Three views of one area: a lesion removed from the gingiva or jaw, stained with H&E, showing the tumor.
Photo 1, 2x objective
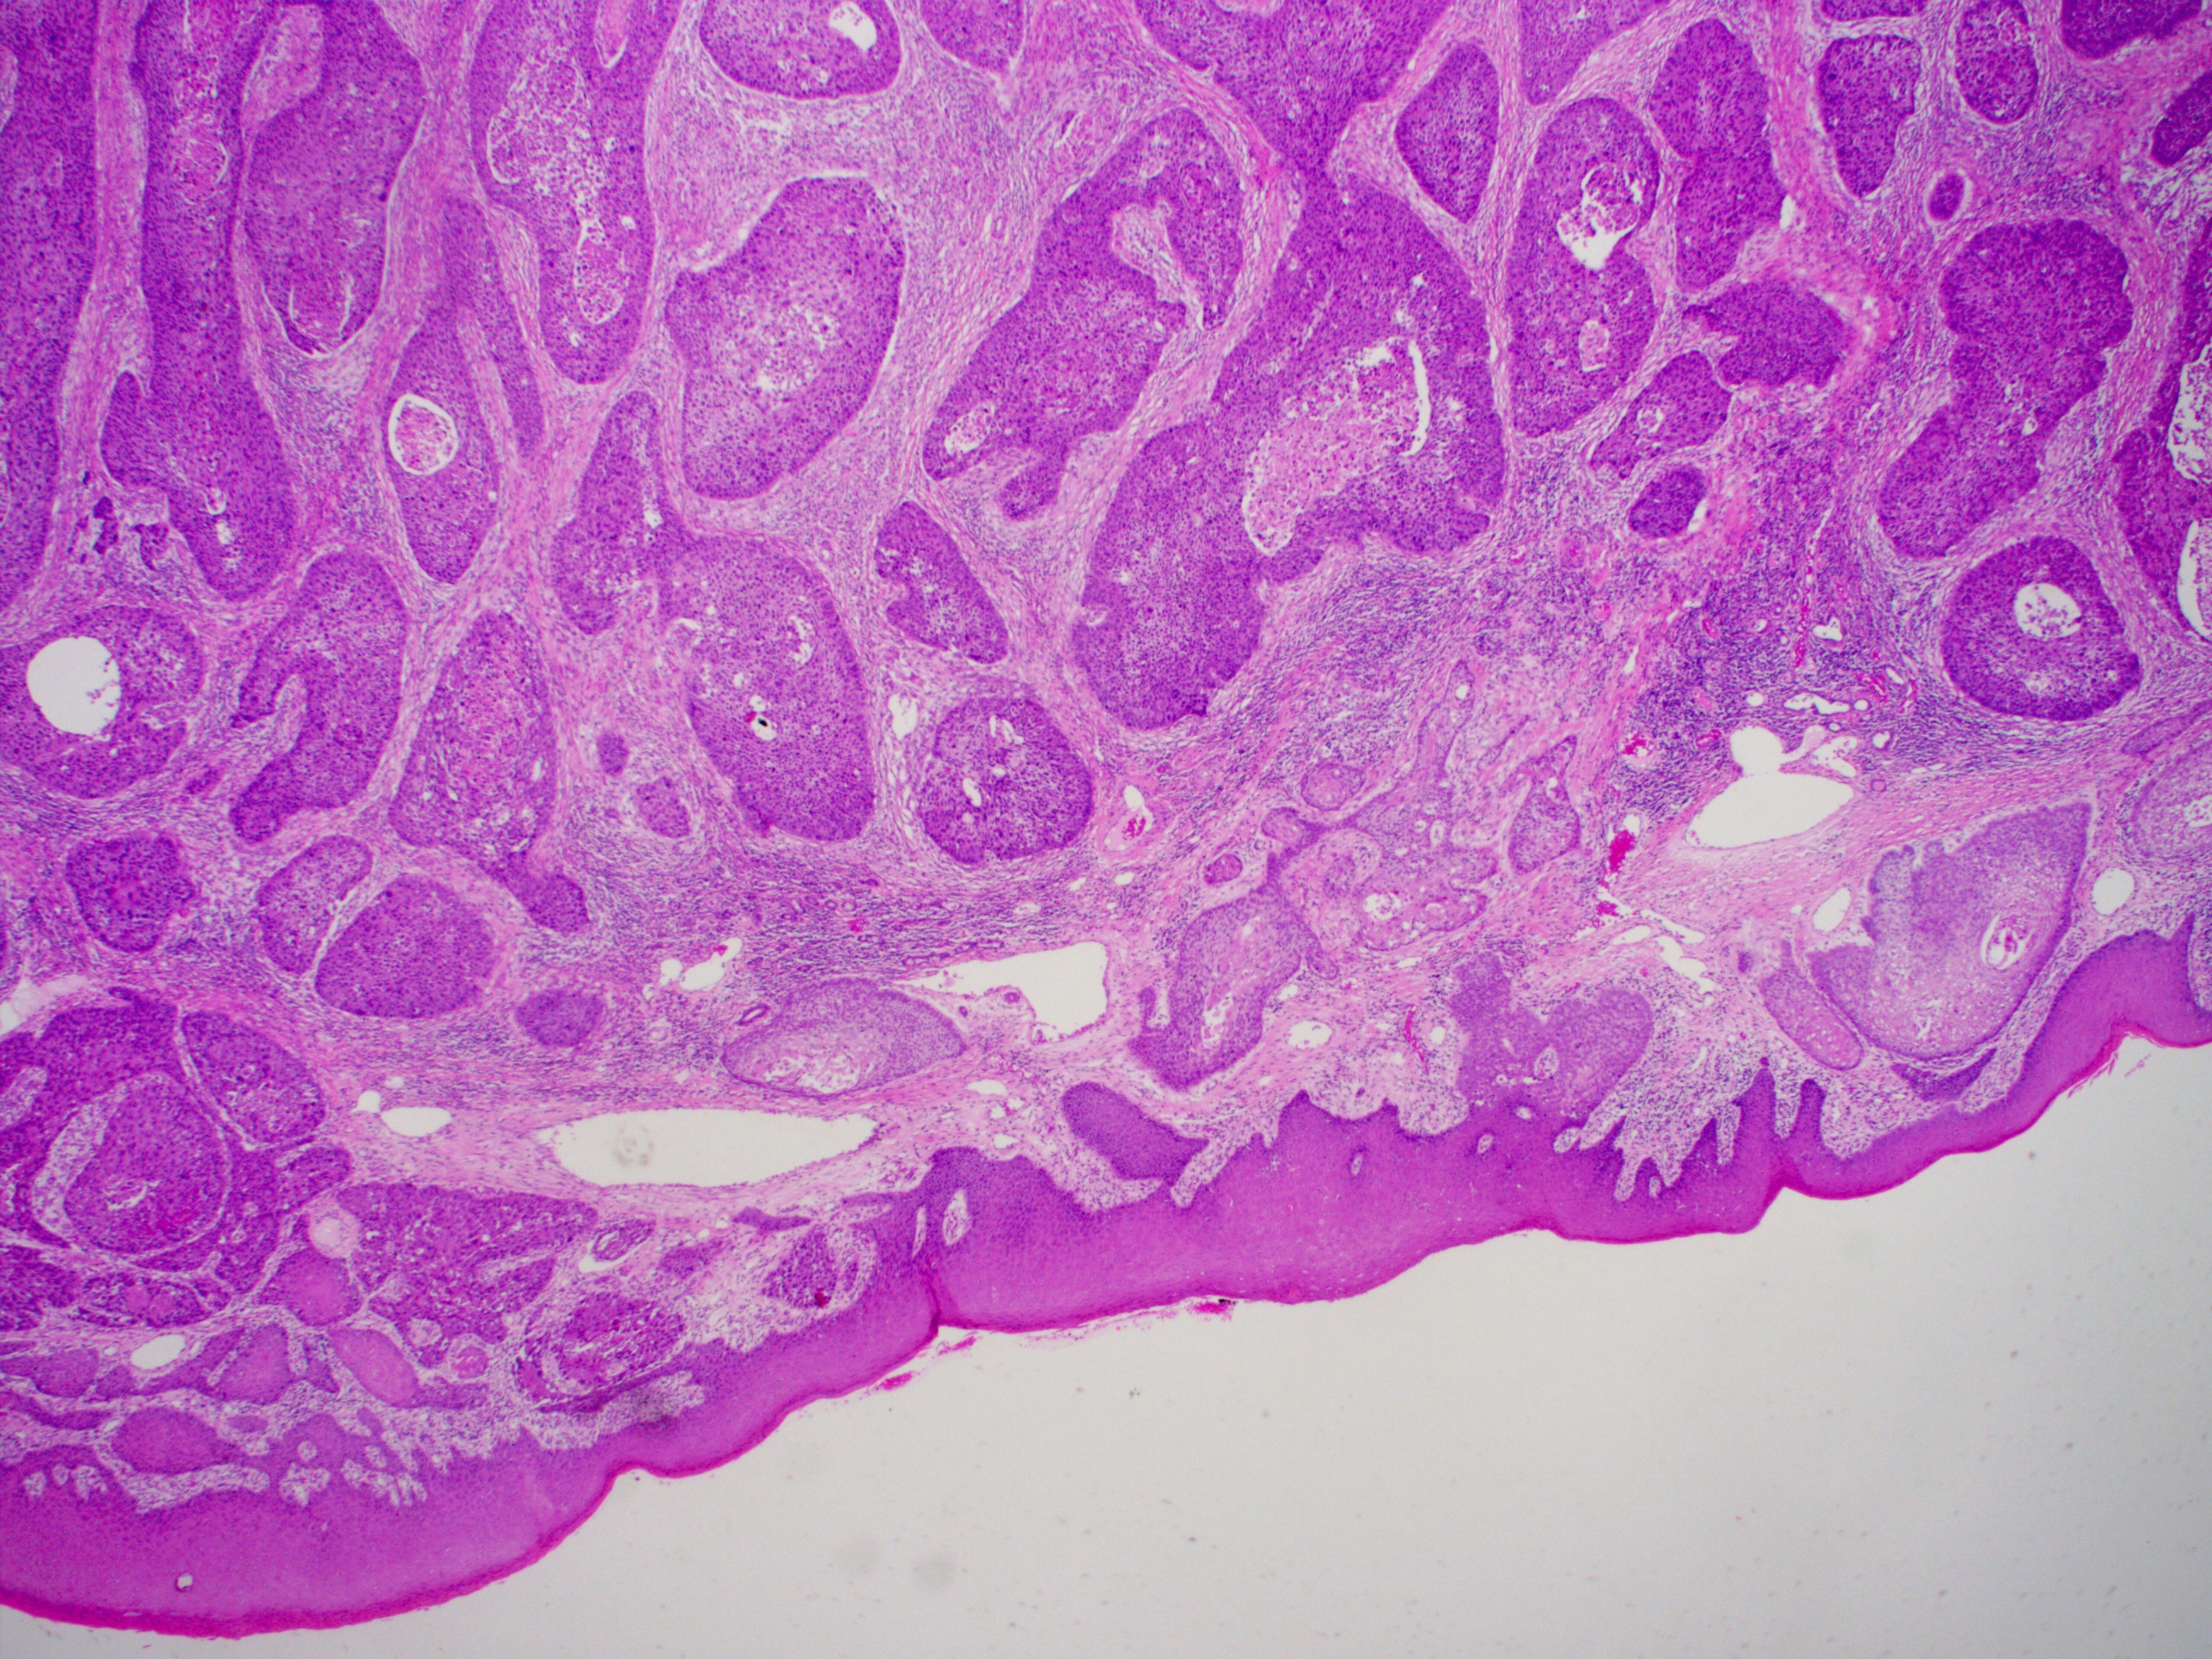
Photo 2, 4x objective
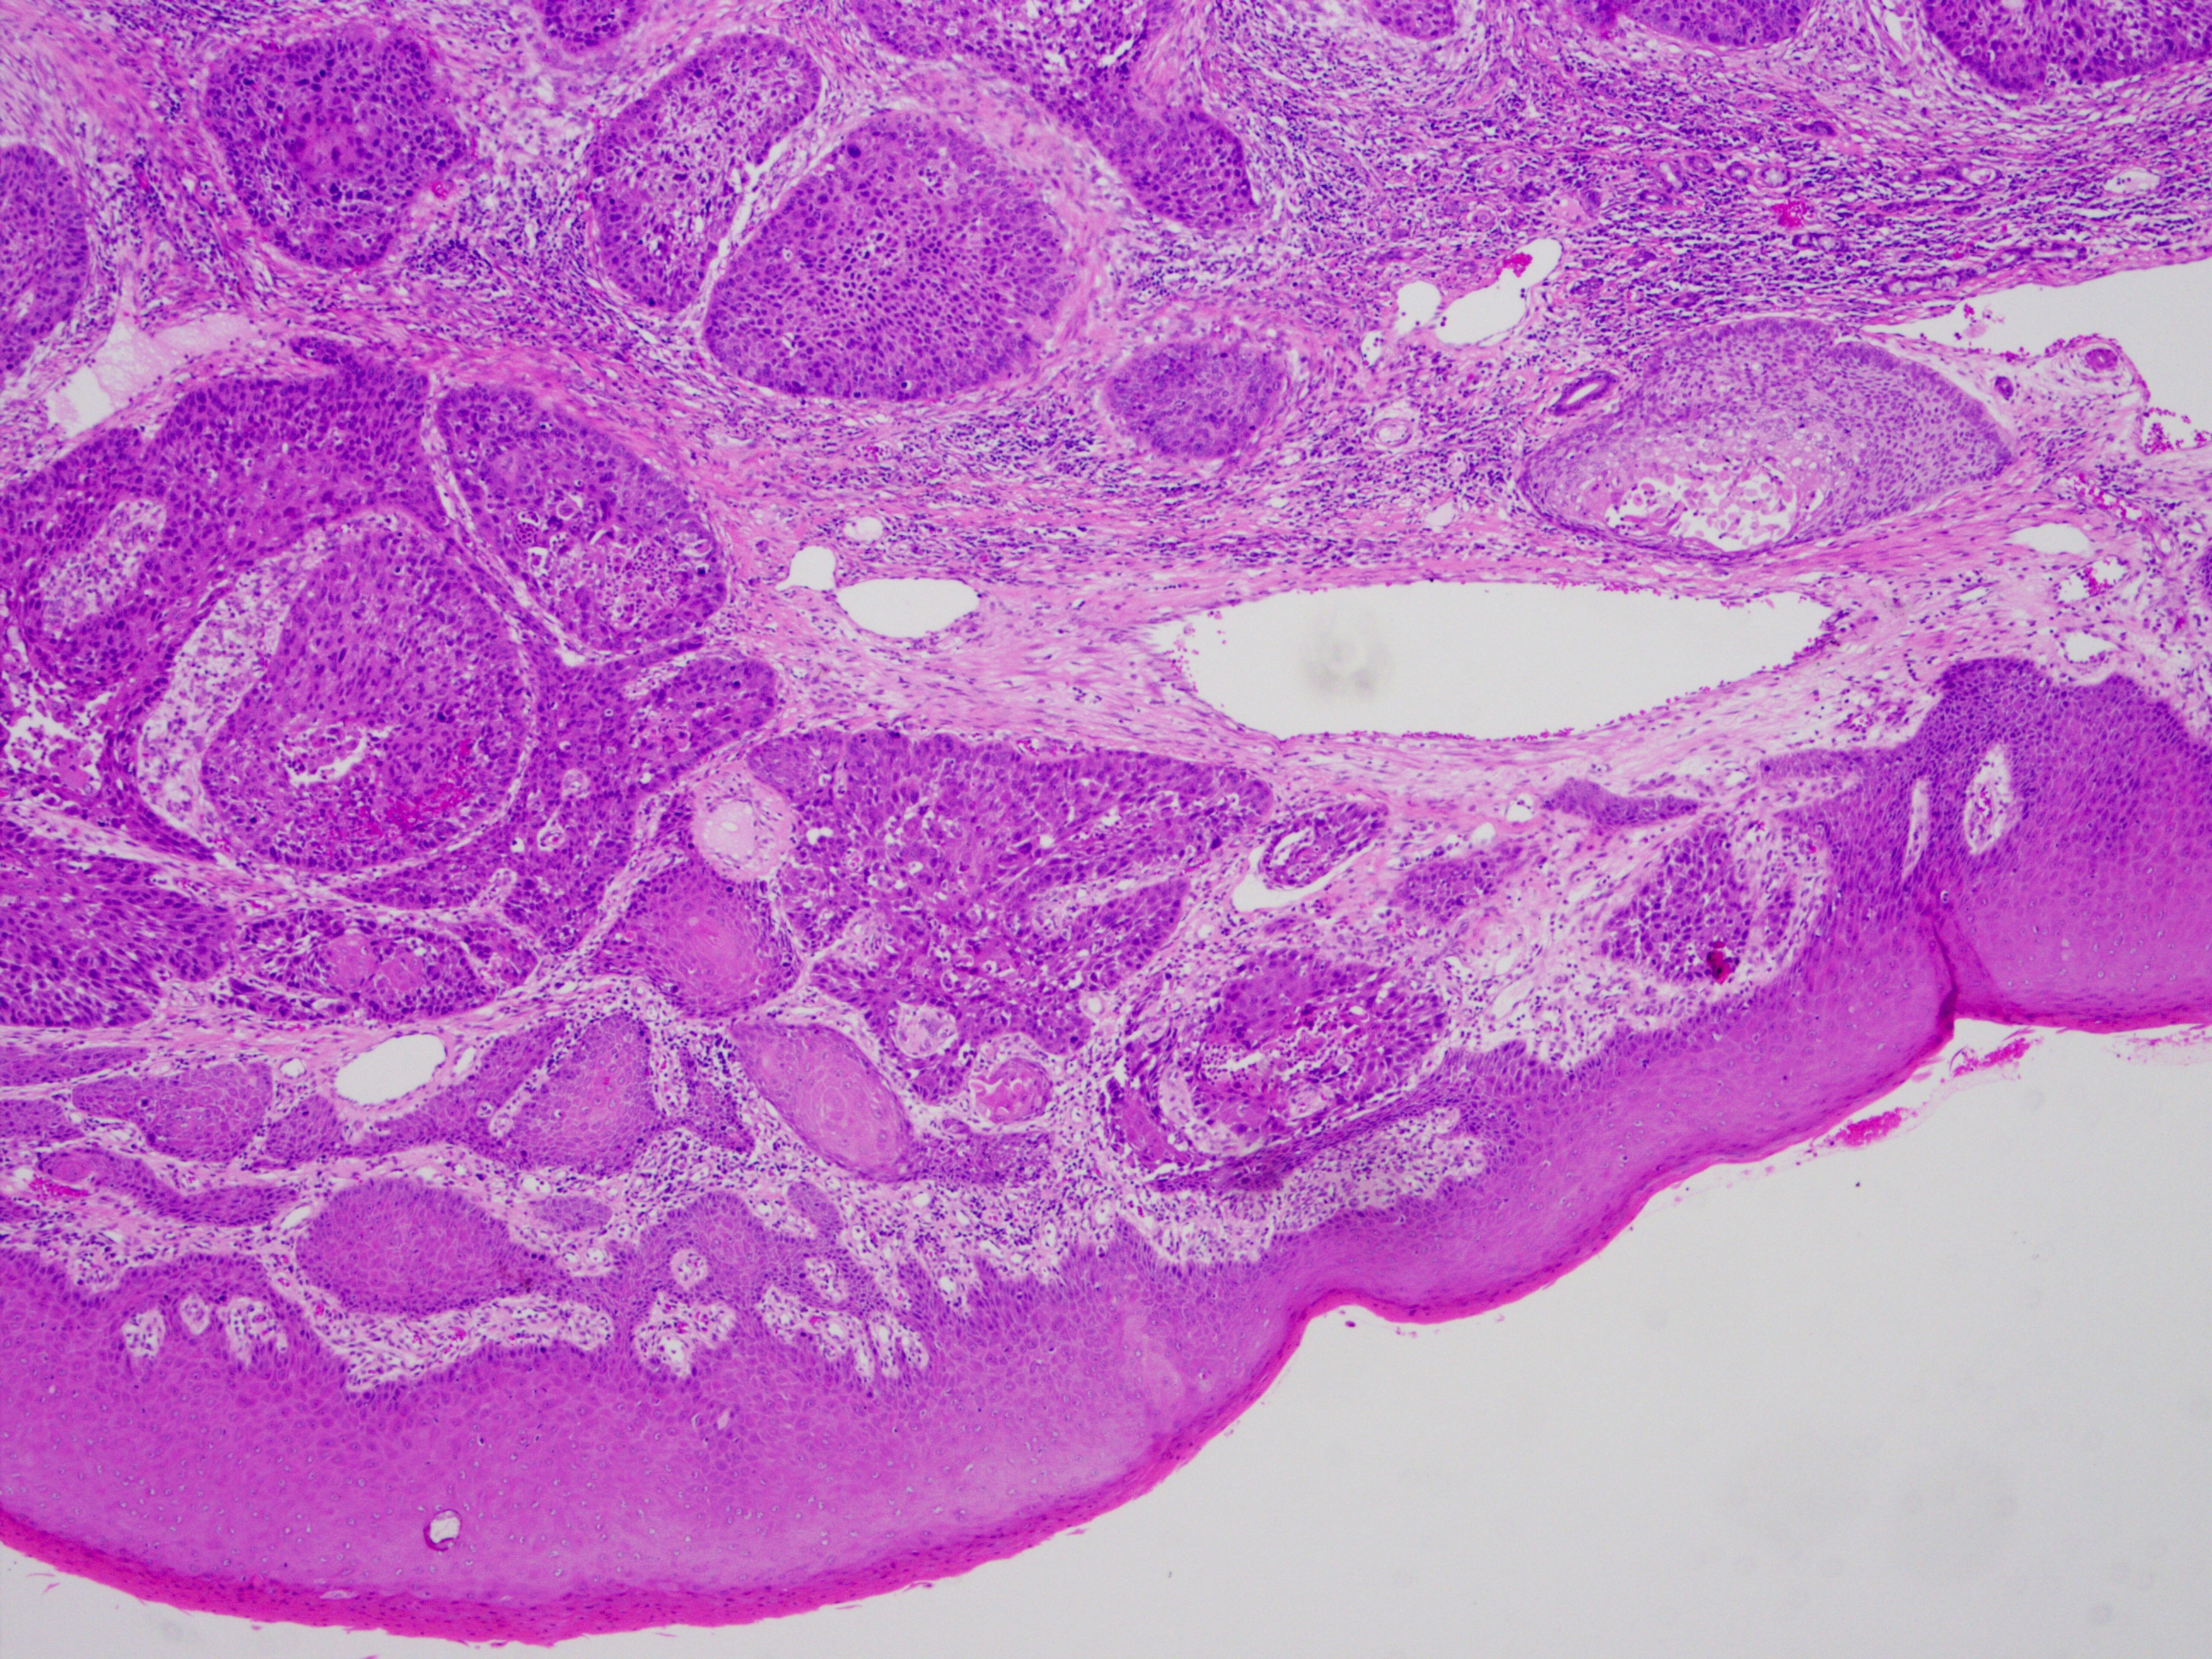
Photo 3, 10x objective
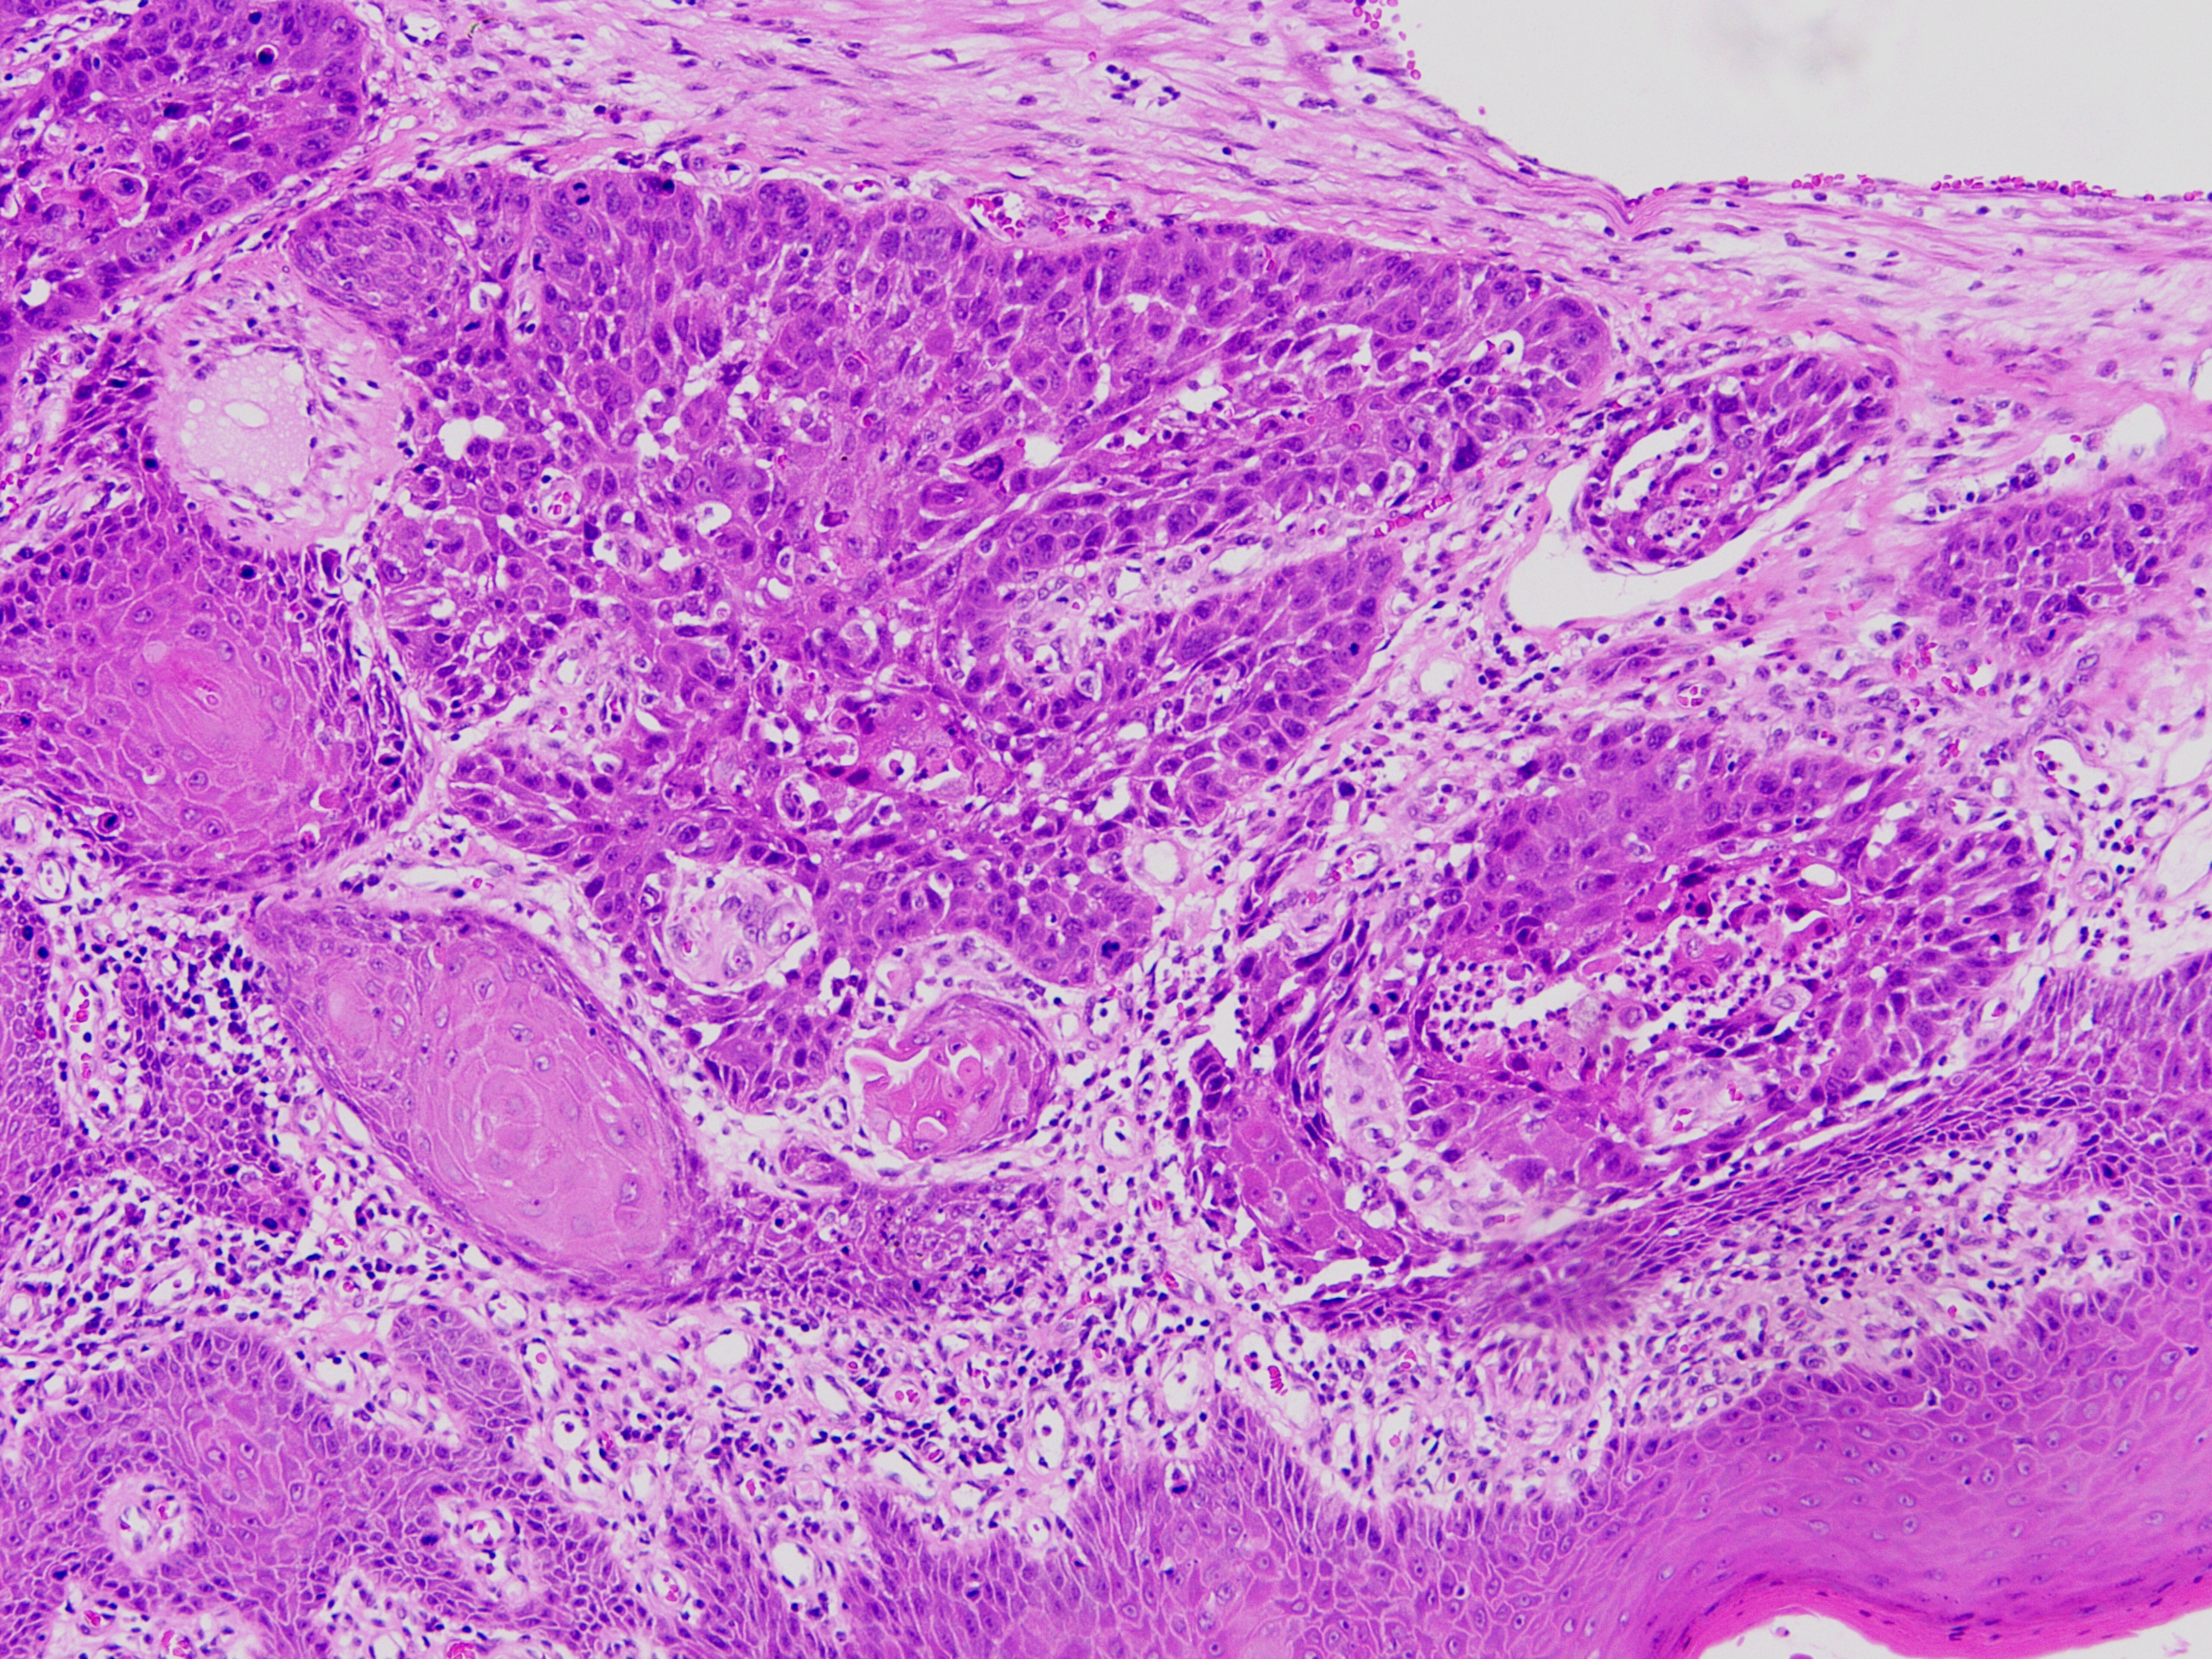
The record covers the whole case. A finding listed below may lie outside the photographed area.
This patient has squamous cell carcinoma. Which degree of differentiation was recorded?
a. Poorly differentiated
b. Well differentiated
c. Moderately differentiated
Answer: c. Moderately differentiated.
The record also documents lymph node metastasis. The record does not list perineural invasion or vascular invasion. The resection margin was clear of tumor.